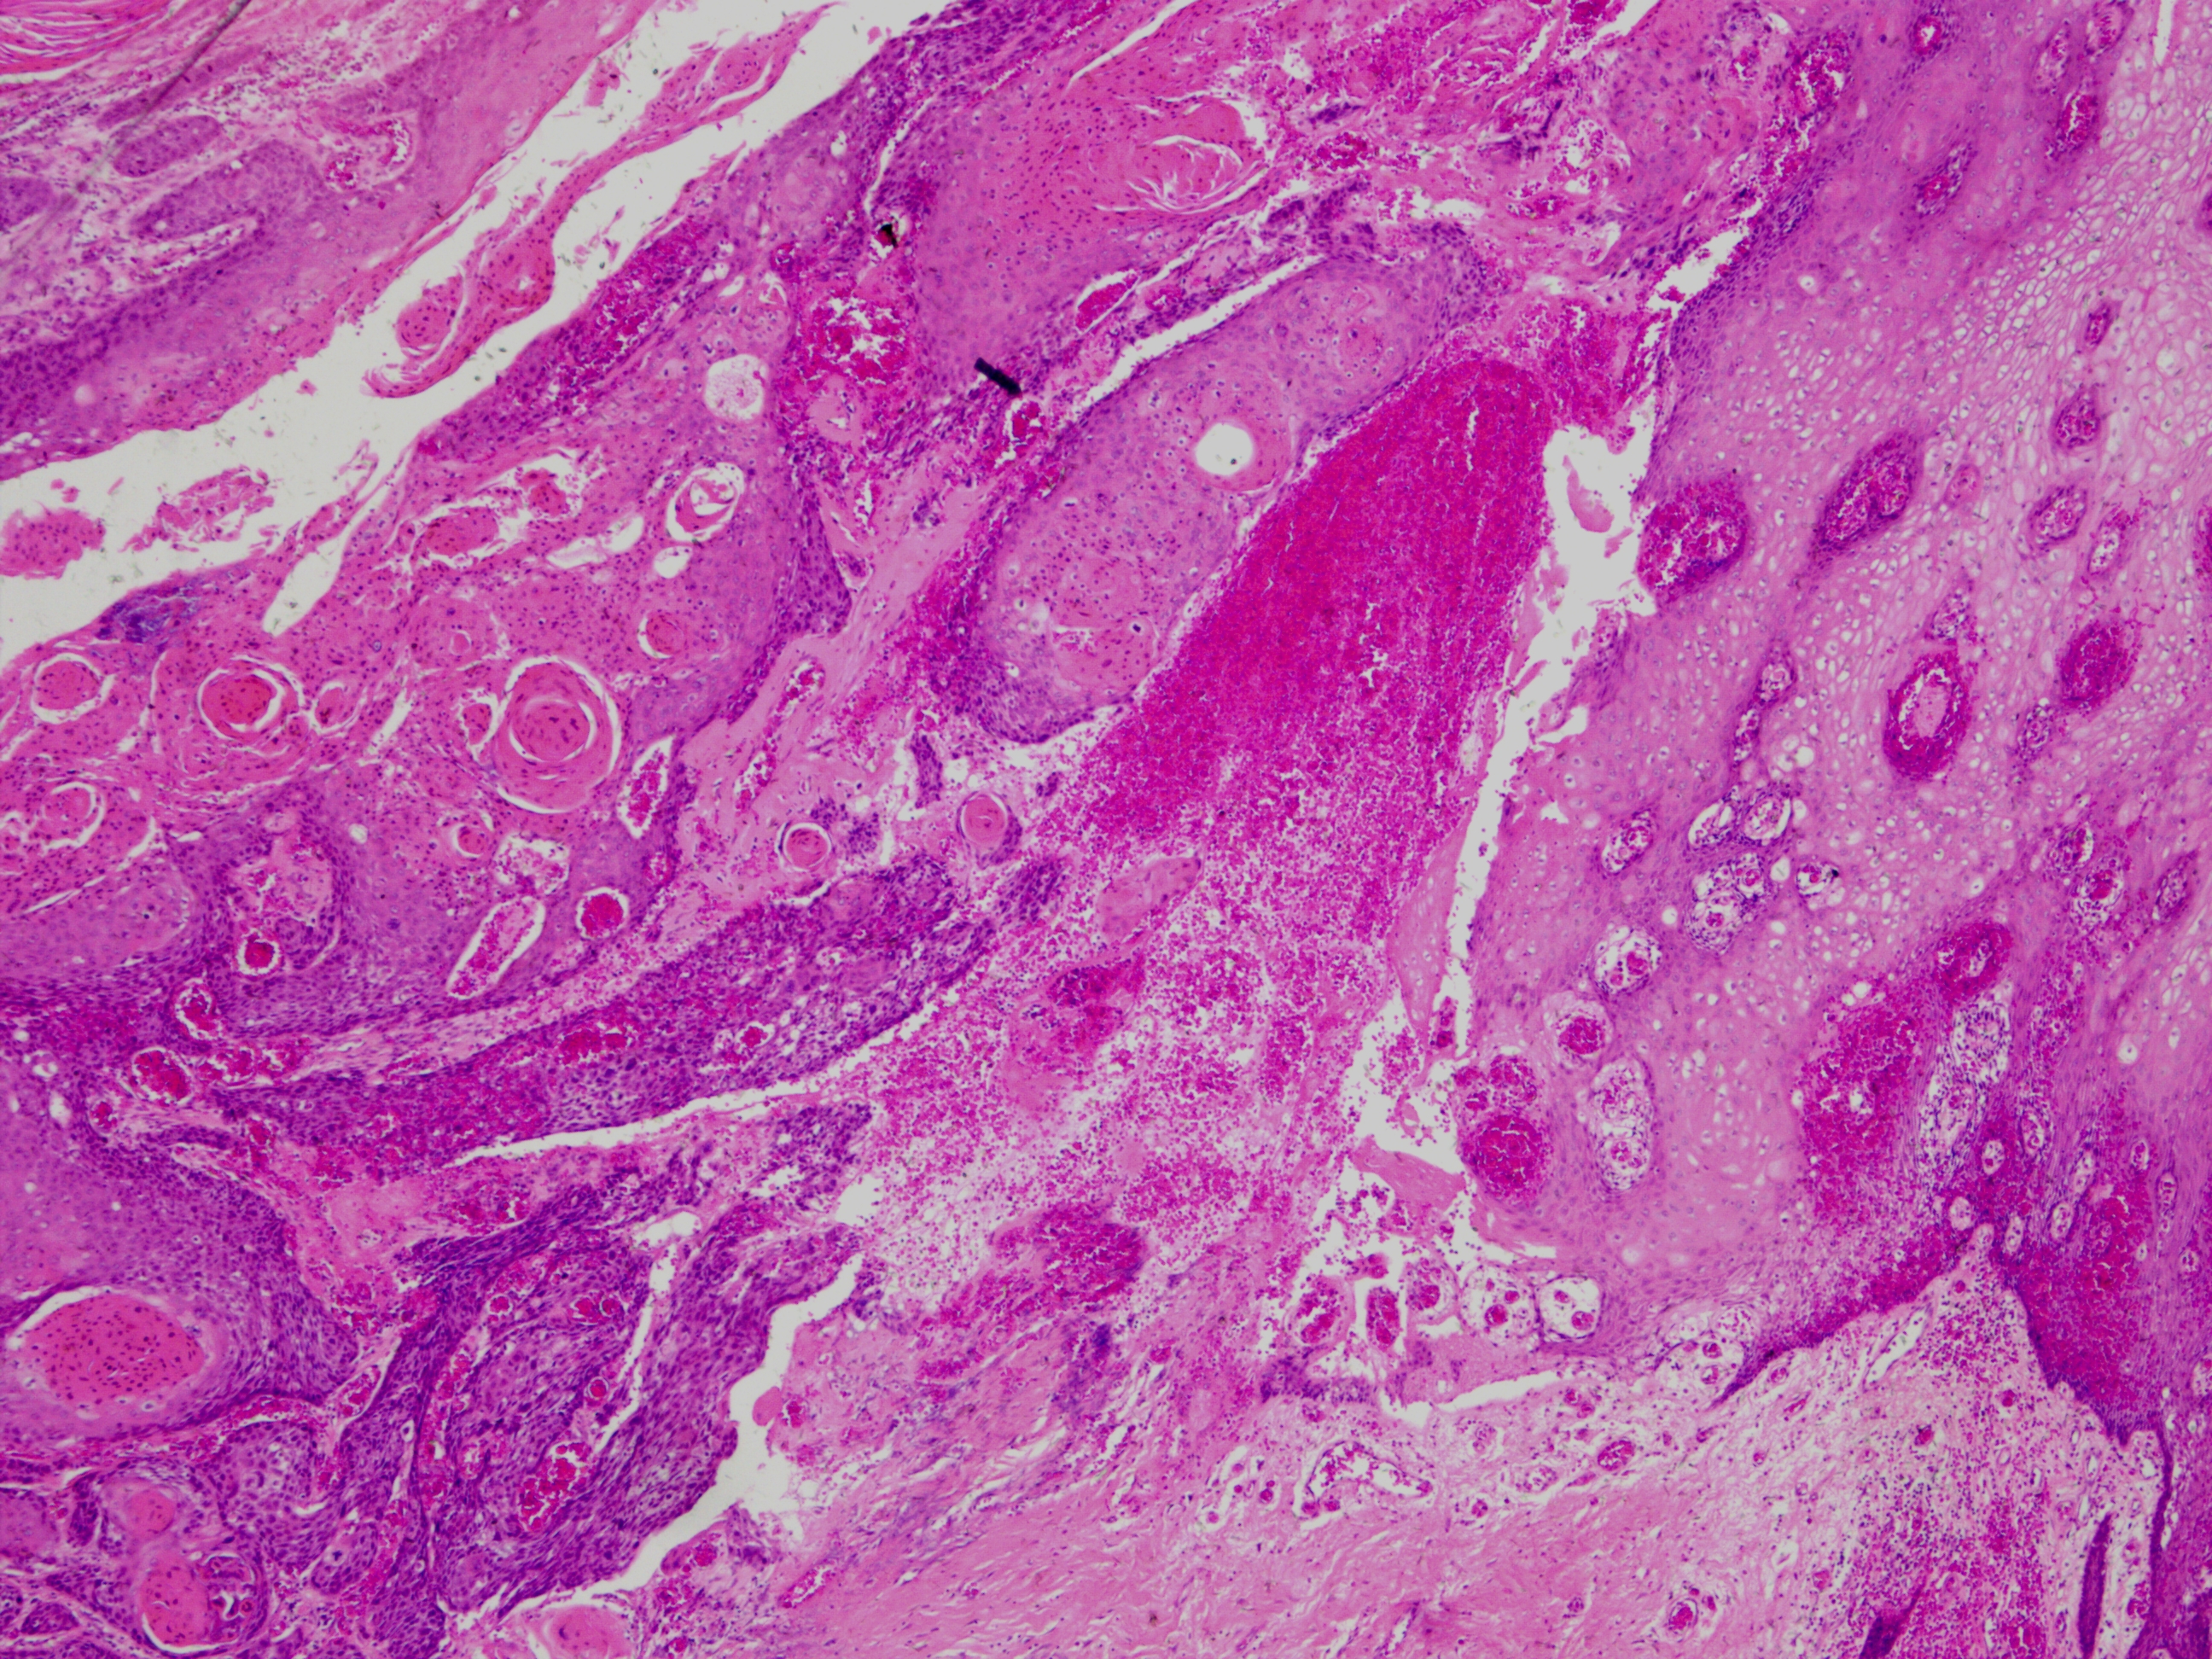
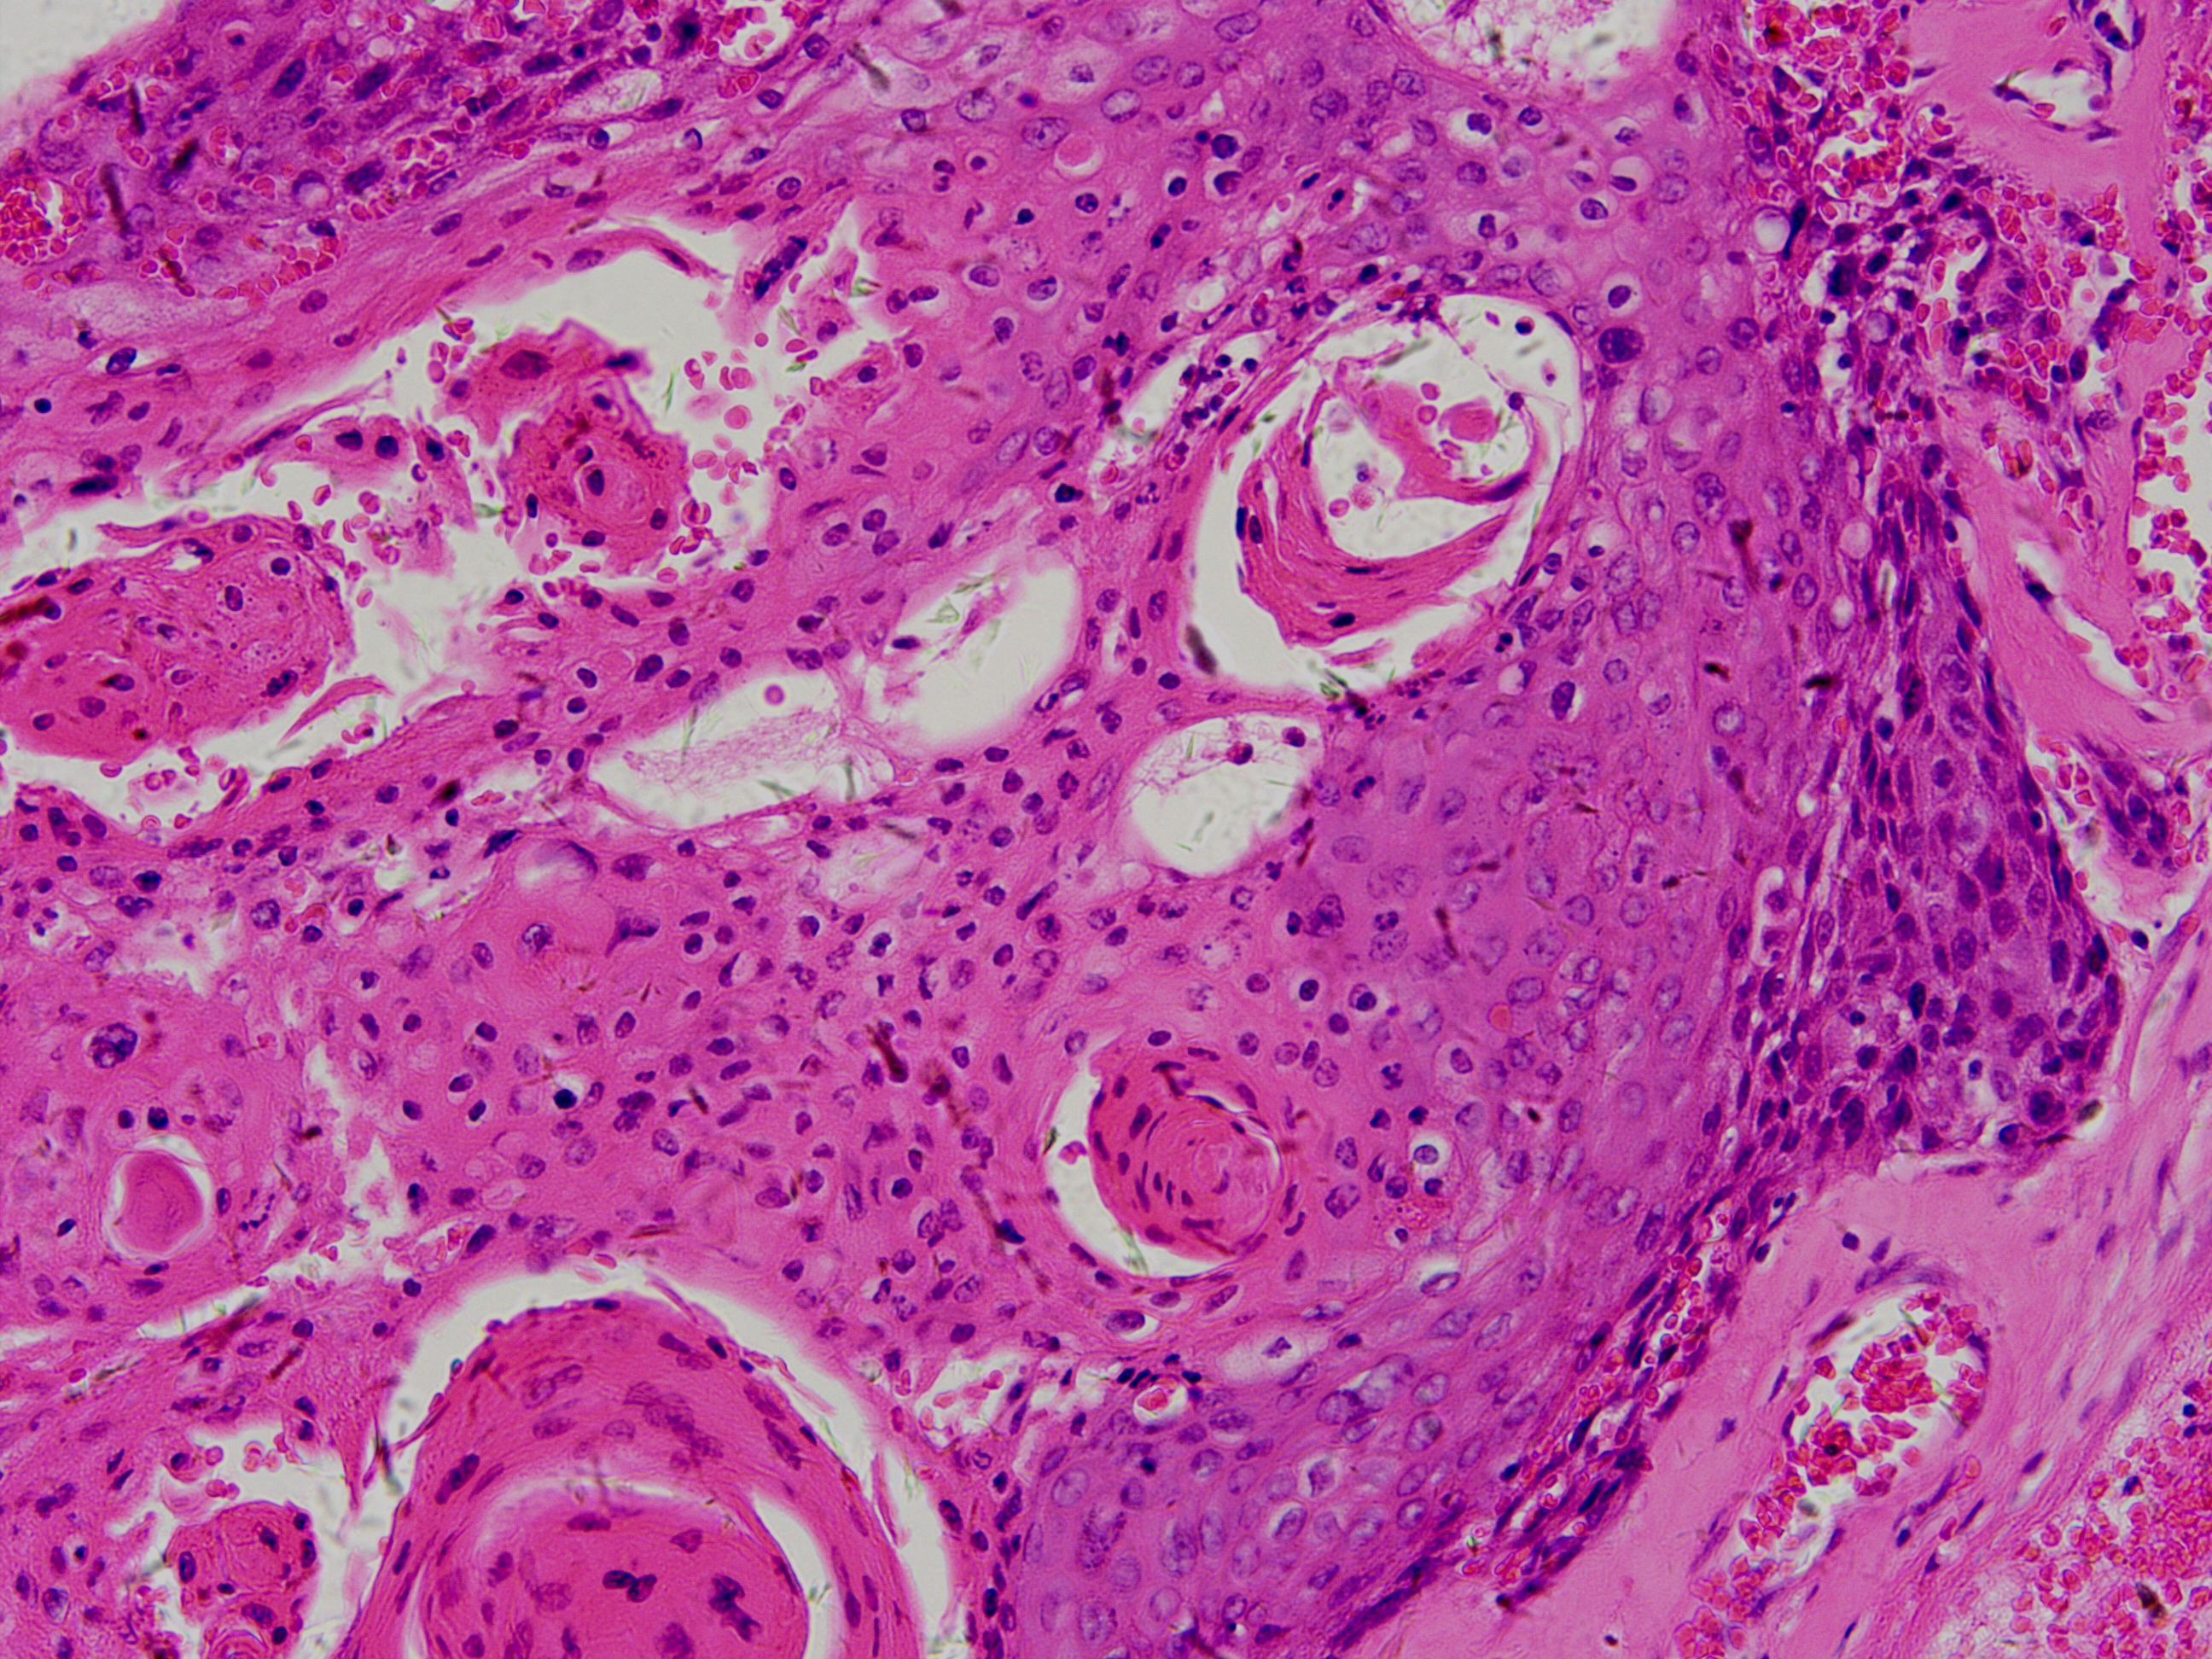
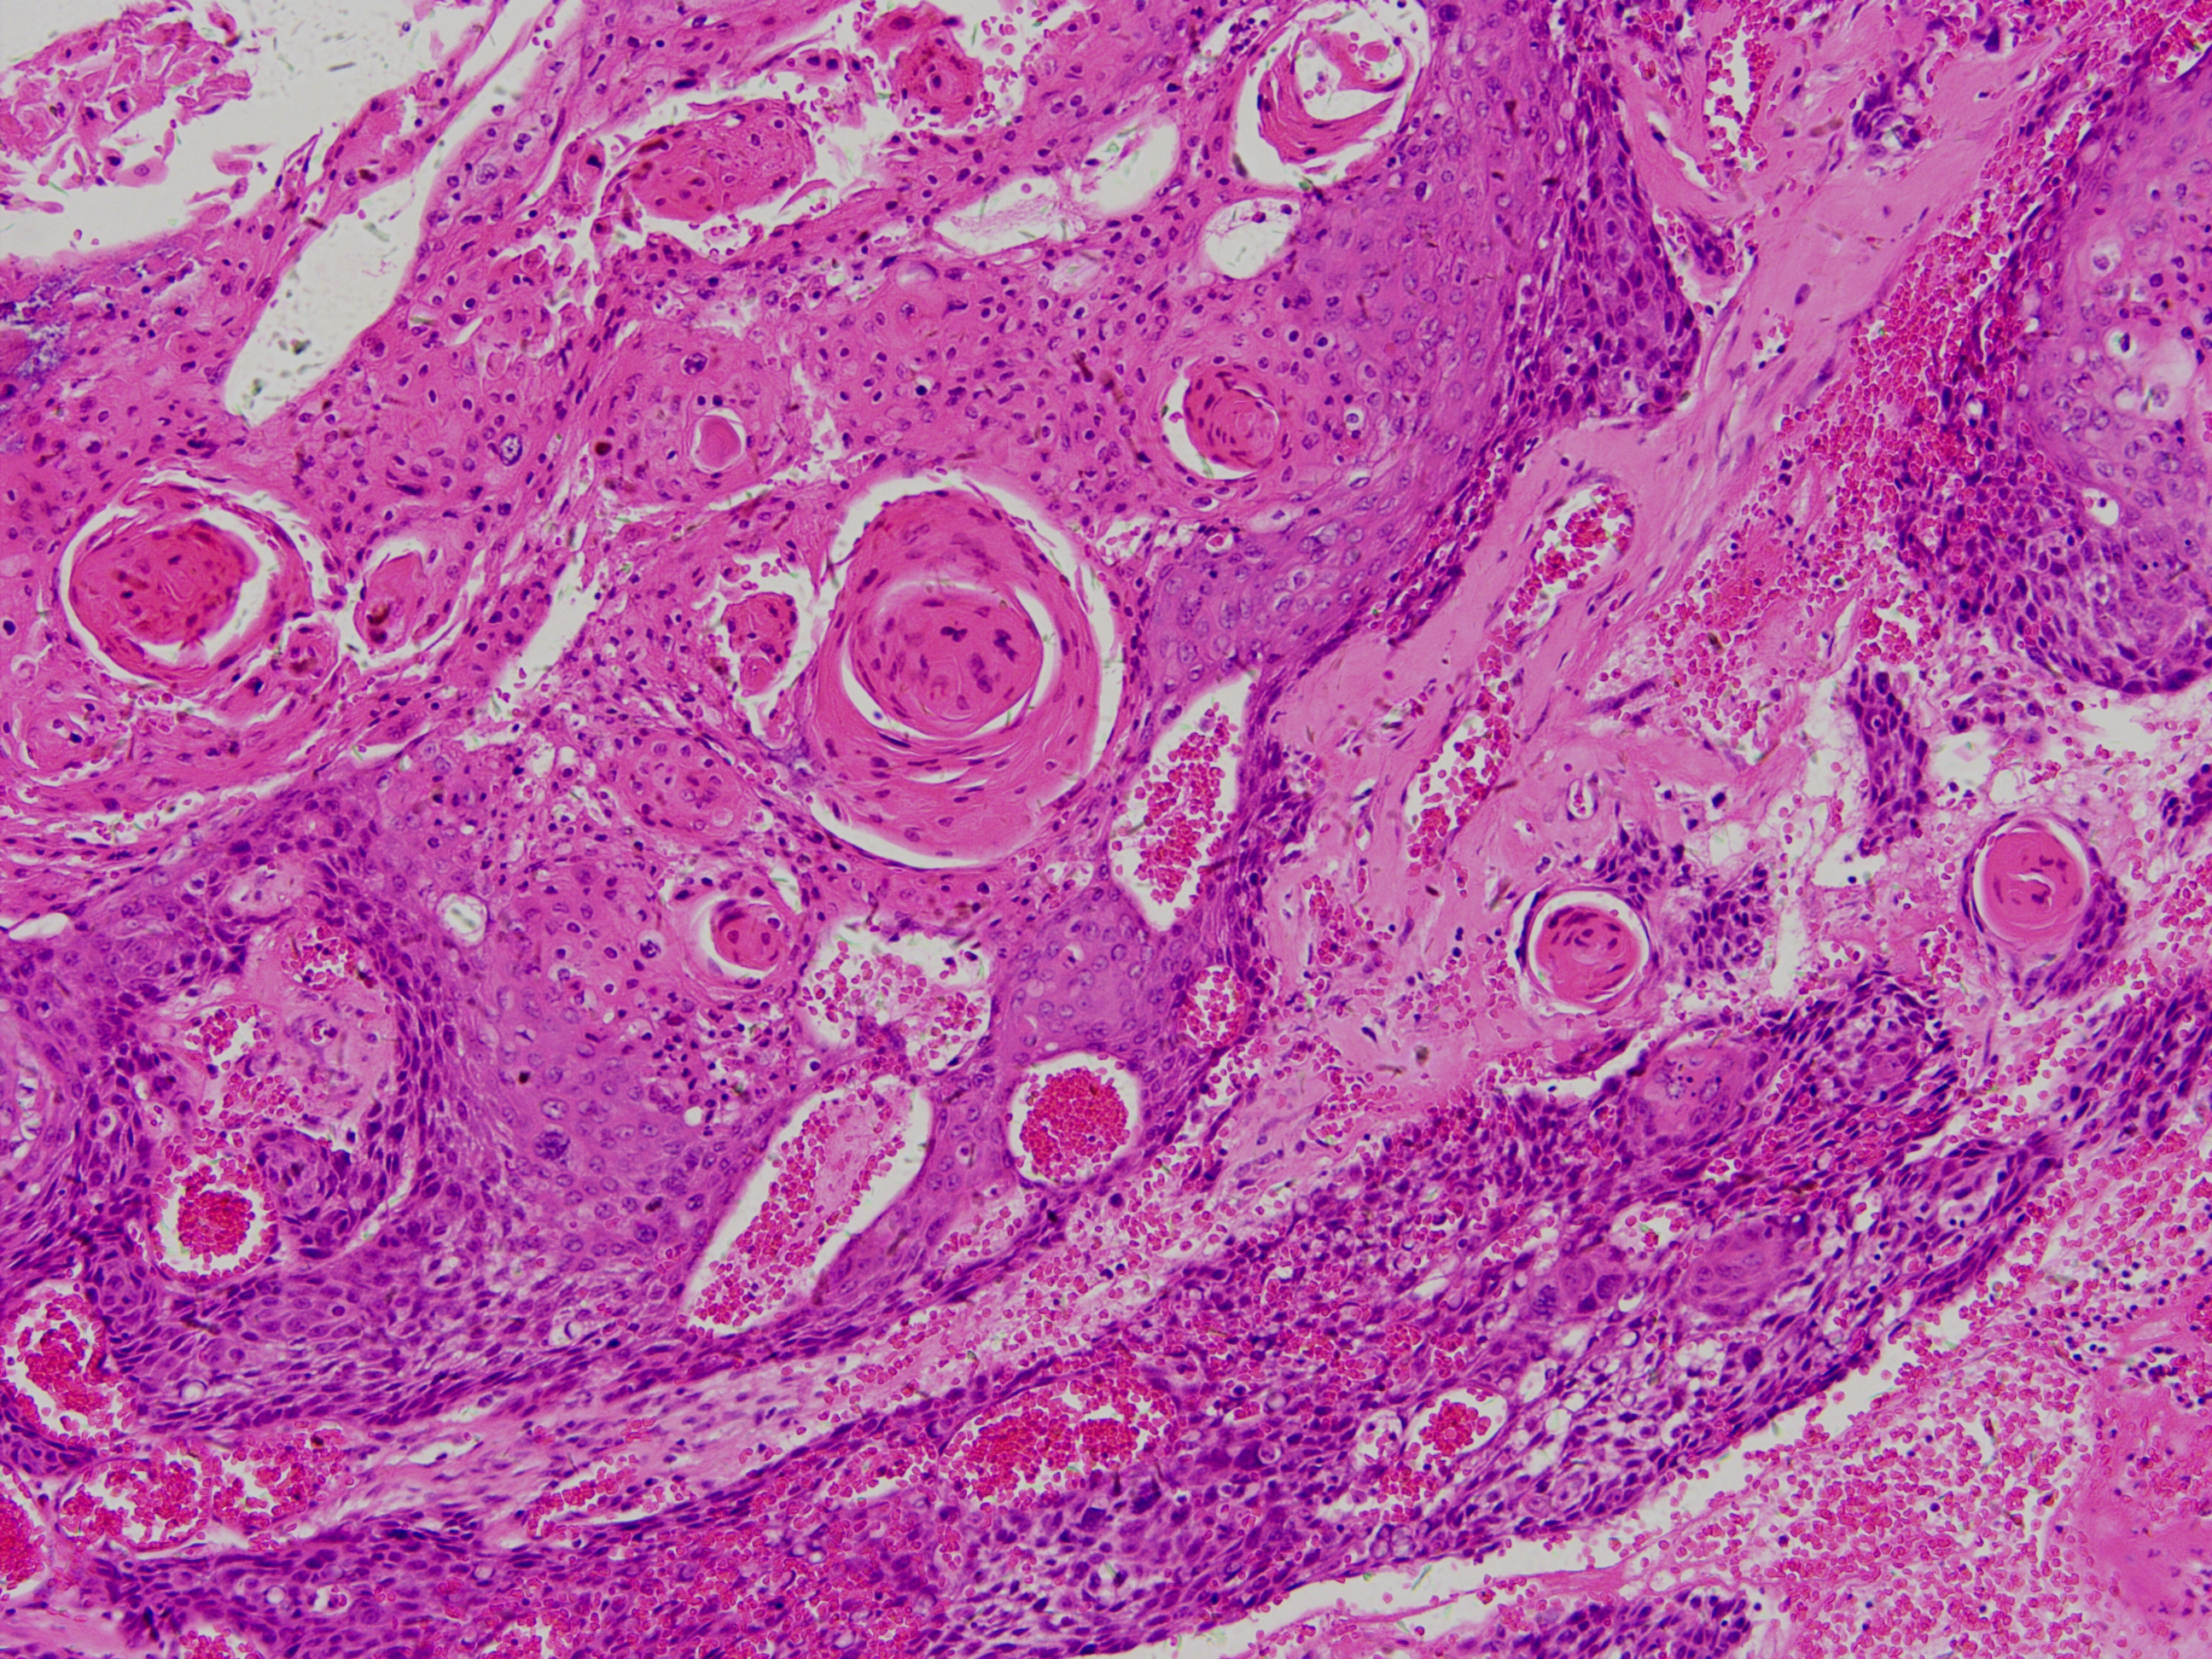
Paraffin section from the gingiva or jaw, H&E: three microscope photos from the lesion at ×40, ×200 and ×100, in that order.
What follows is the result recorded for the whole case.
The patient's tumor was reported as moderately differentiated squamous cell carcinoma (G2).